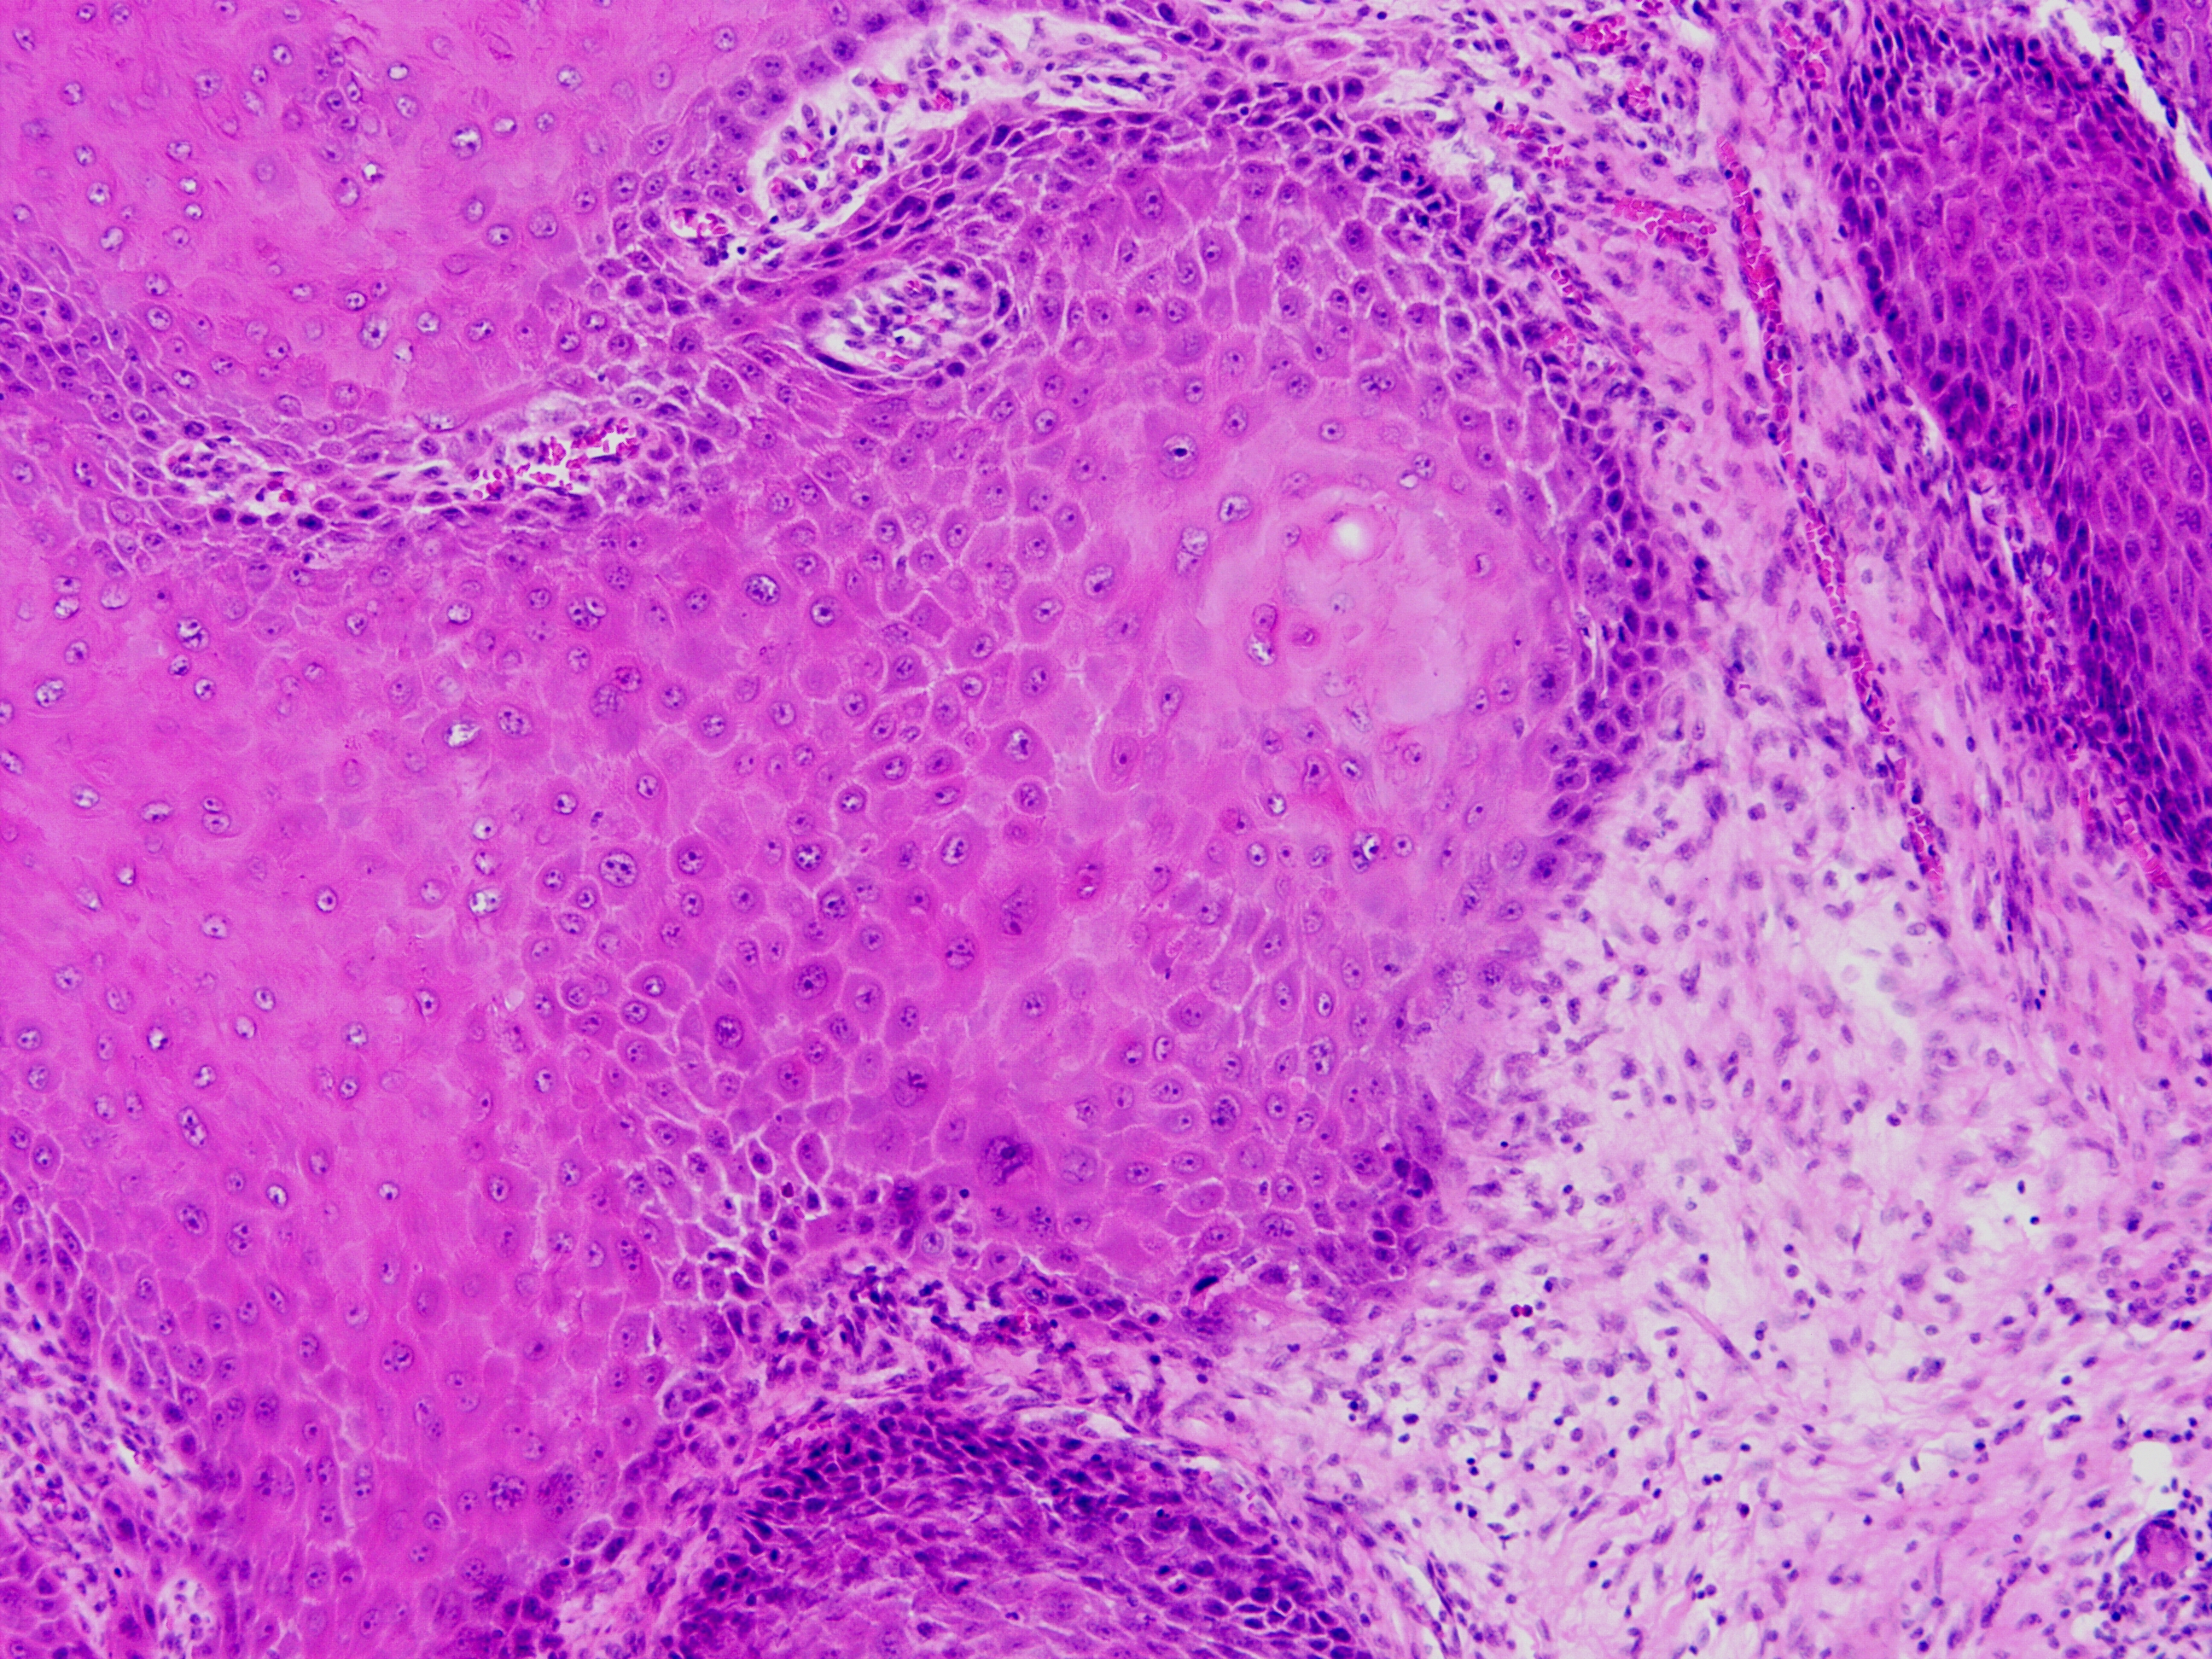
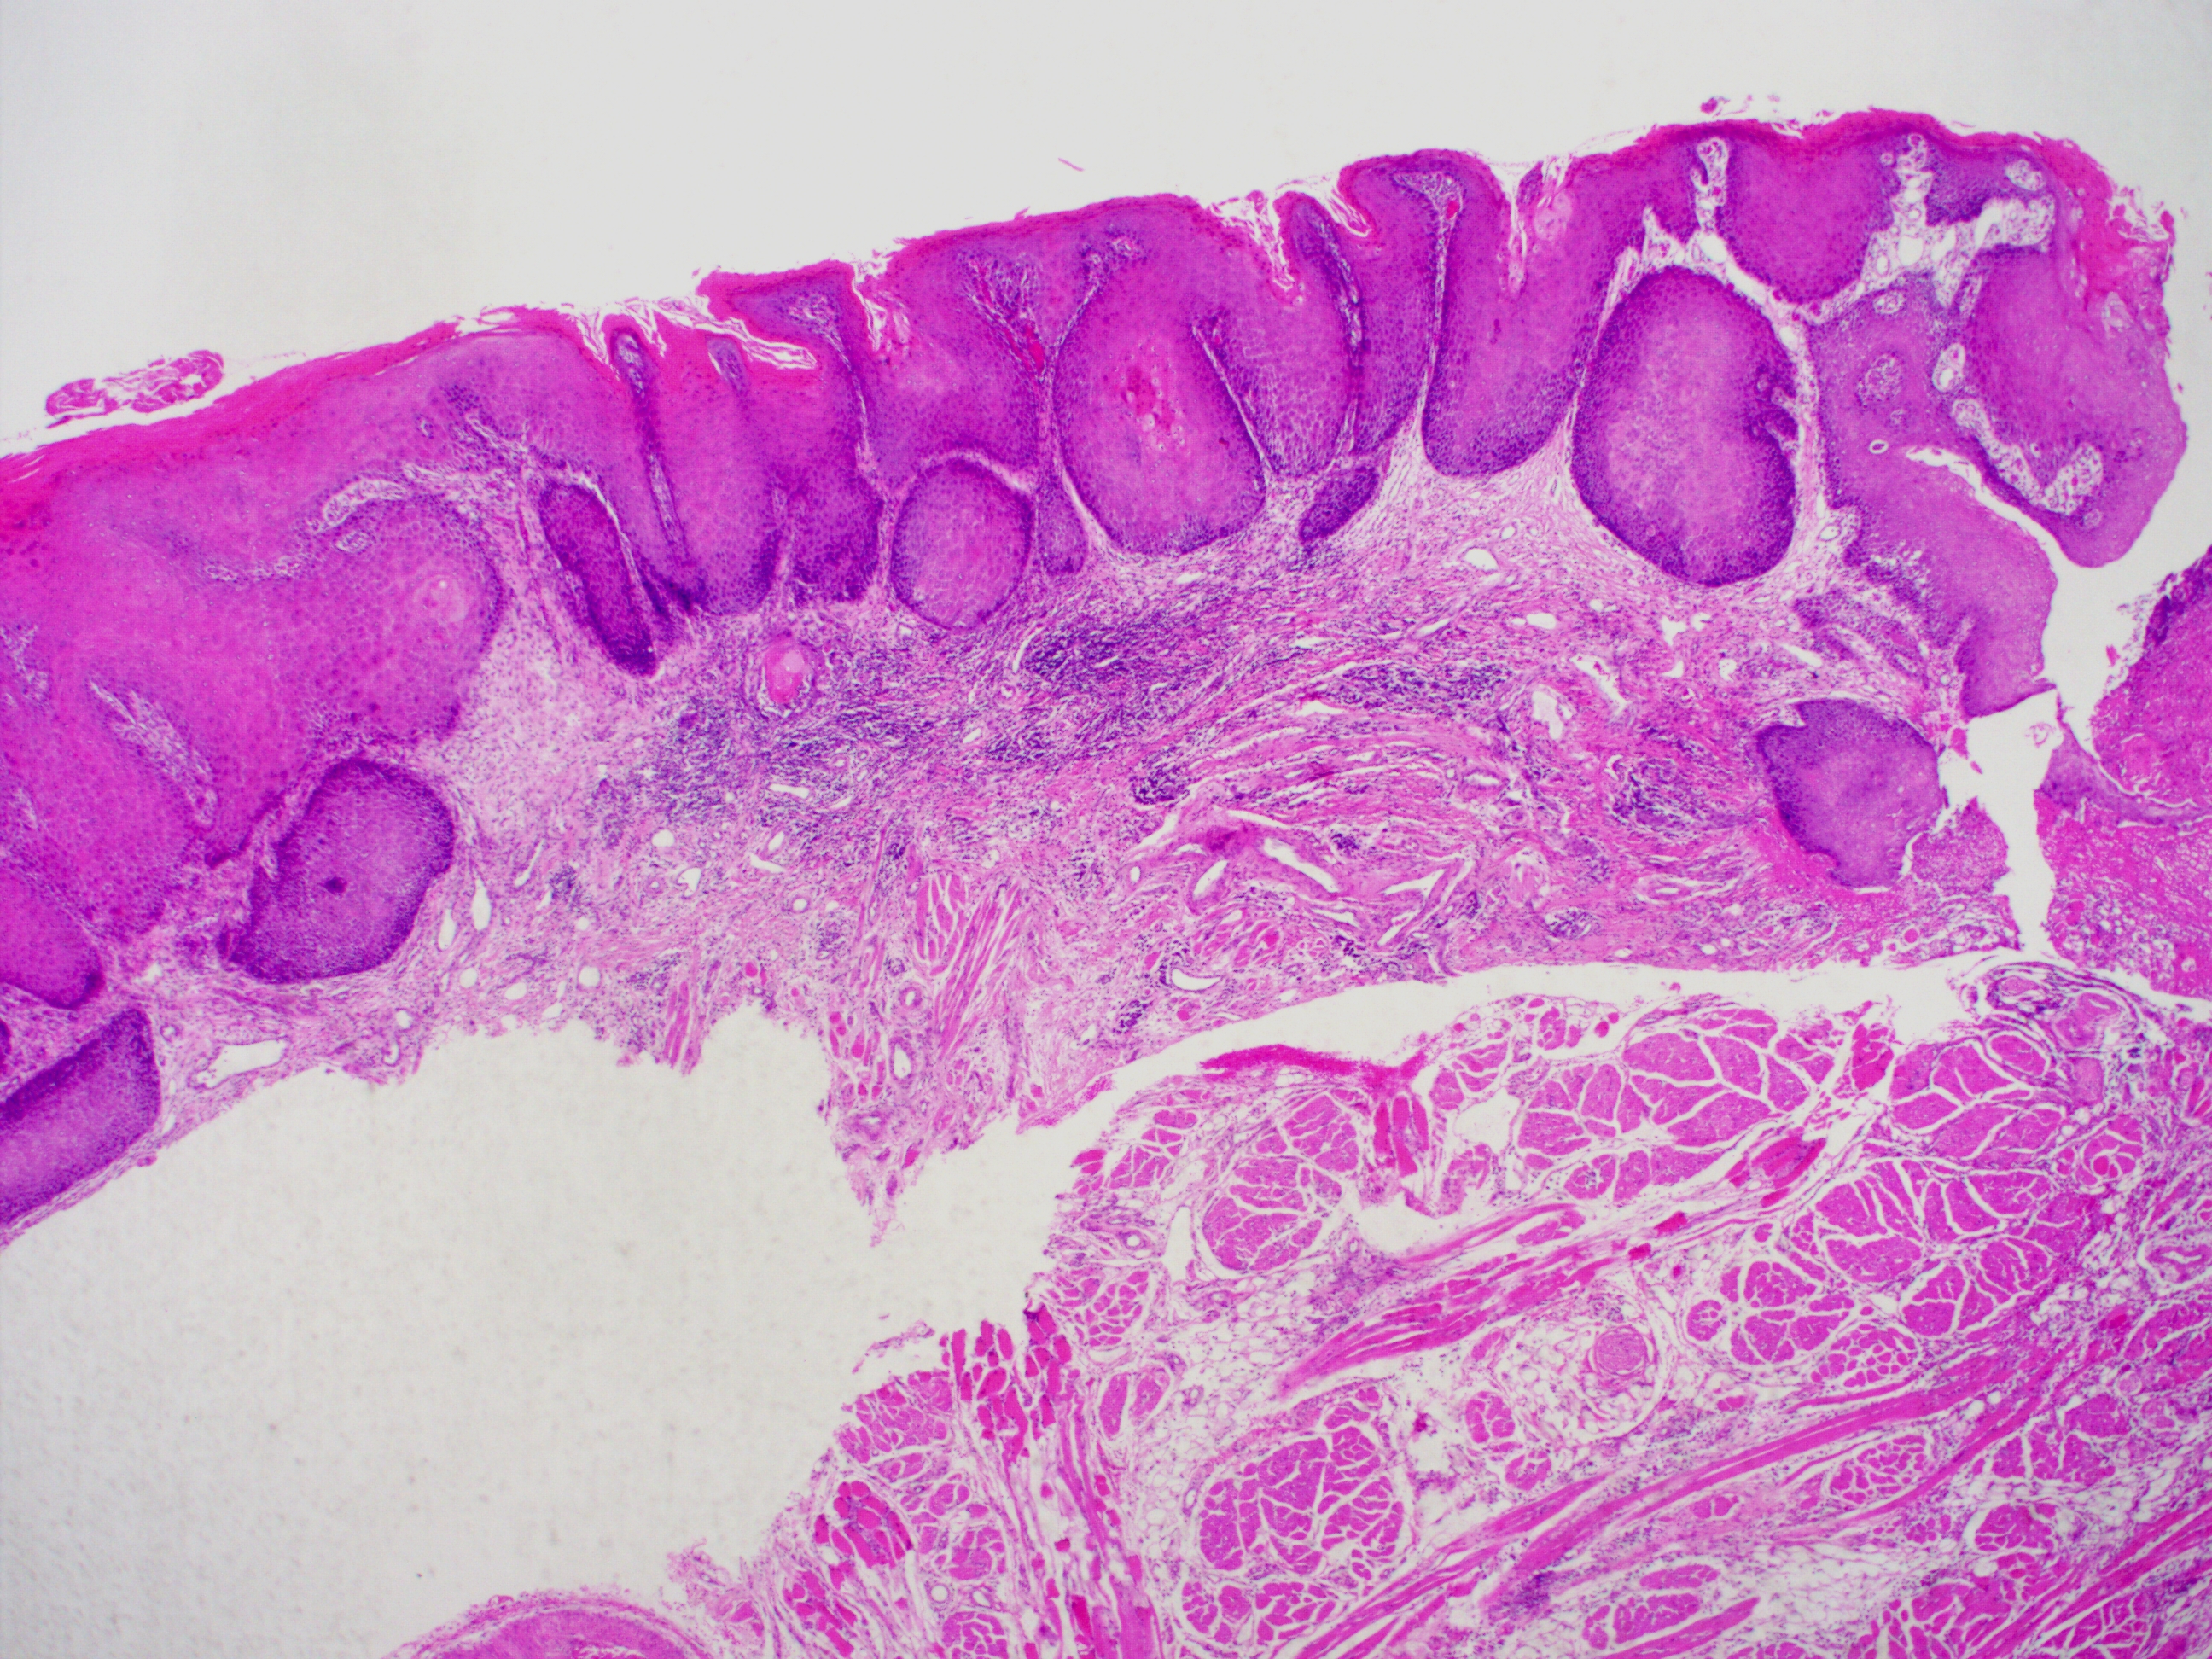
H&E section from the tongue showing the center of the lesion.
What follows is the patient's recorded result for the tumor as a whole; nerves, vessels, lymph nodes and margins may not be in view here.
{"diagnosis": "squamous cell carcinoma", "recorded_in_chart": {"perineural_invasion": false, "vascular_invasion": false, "lymph_node_metastasis": false, "resection_margin": "negative"}}